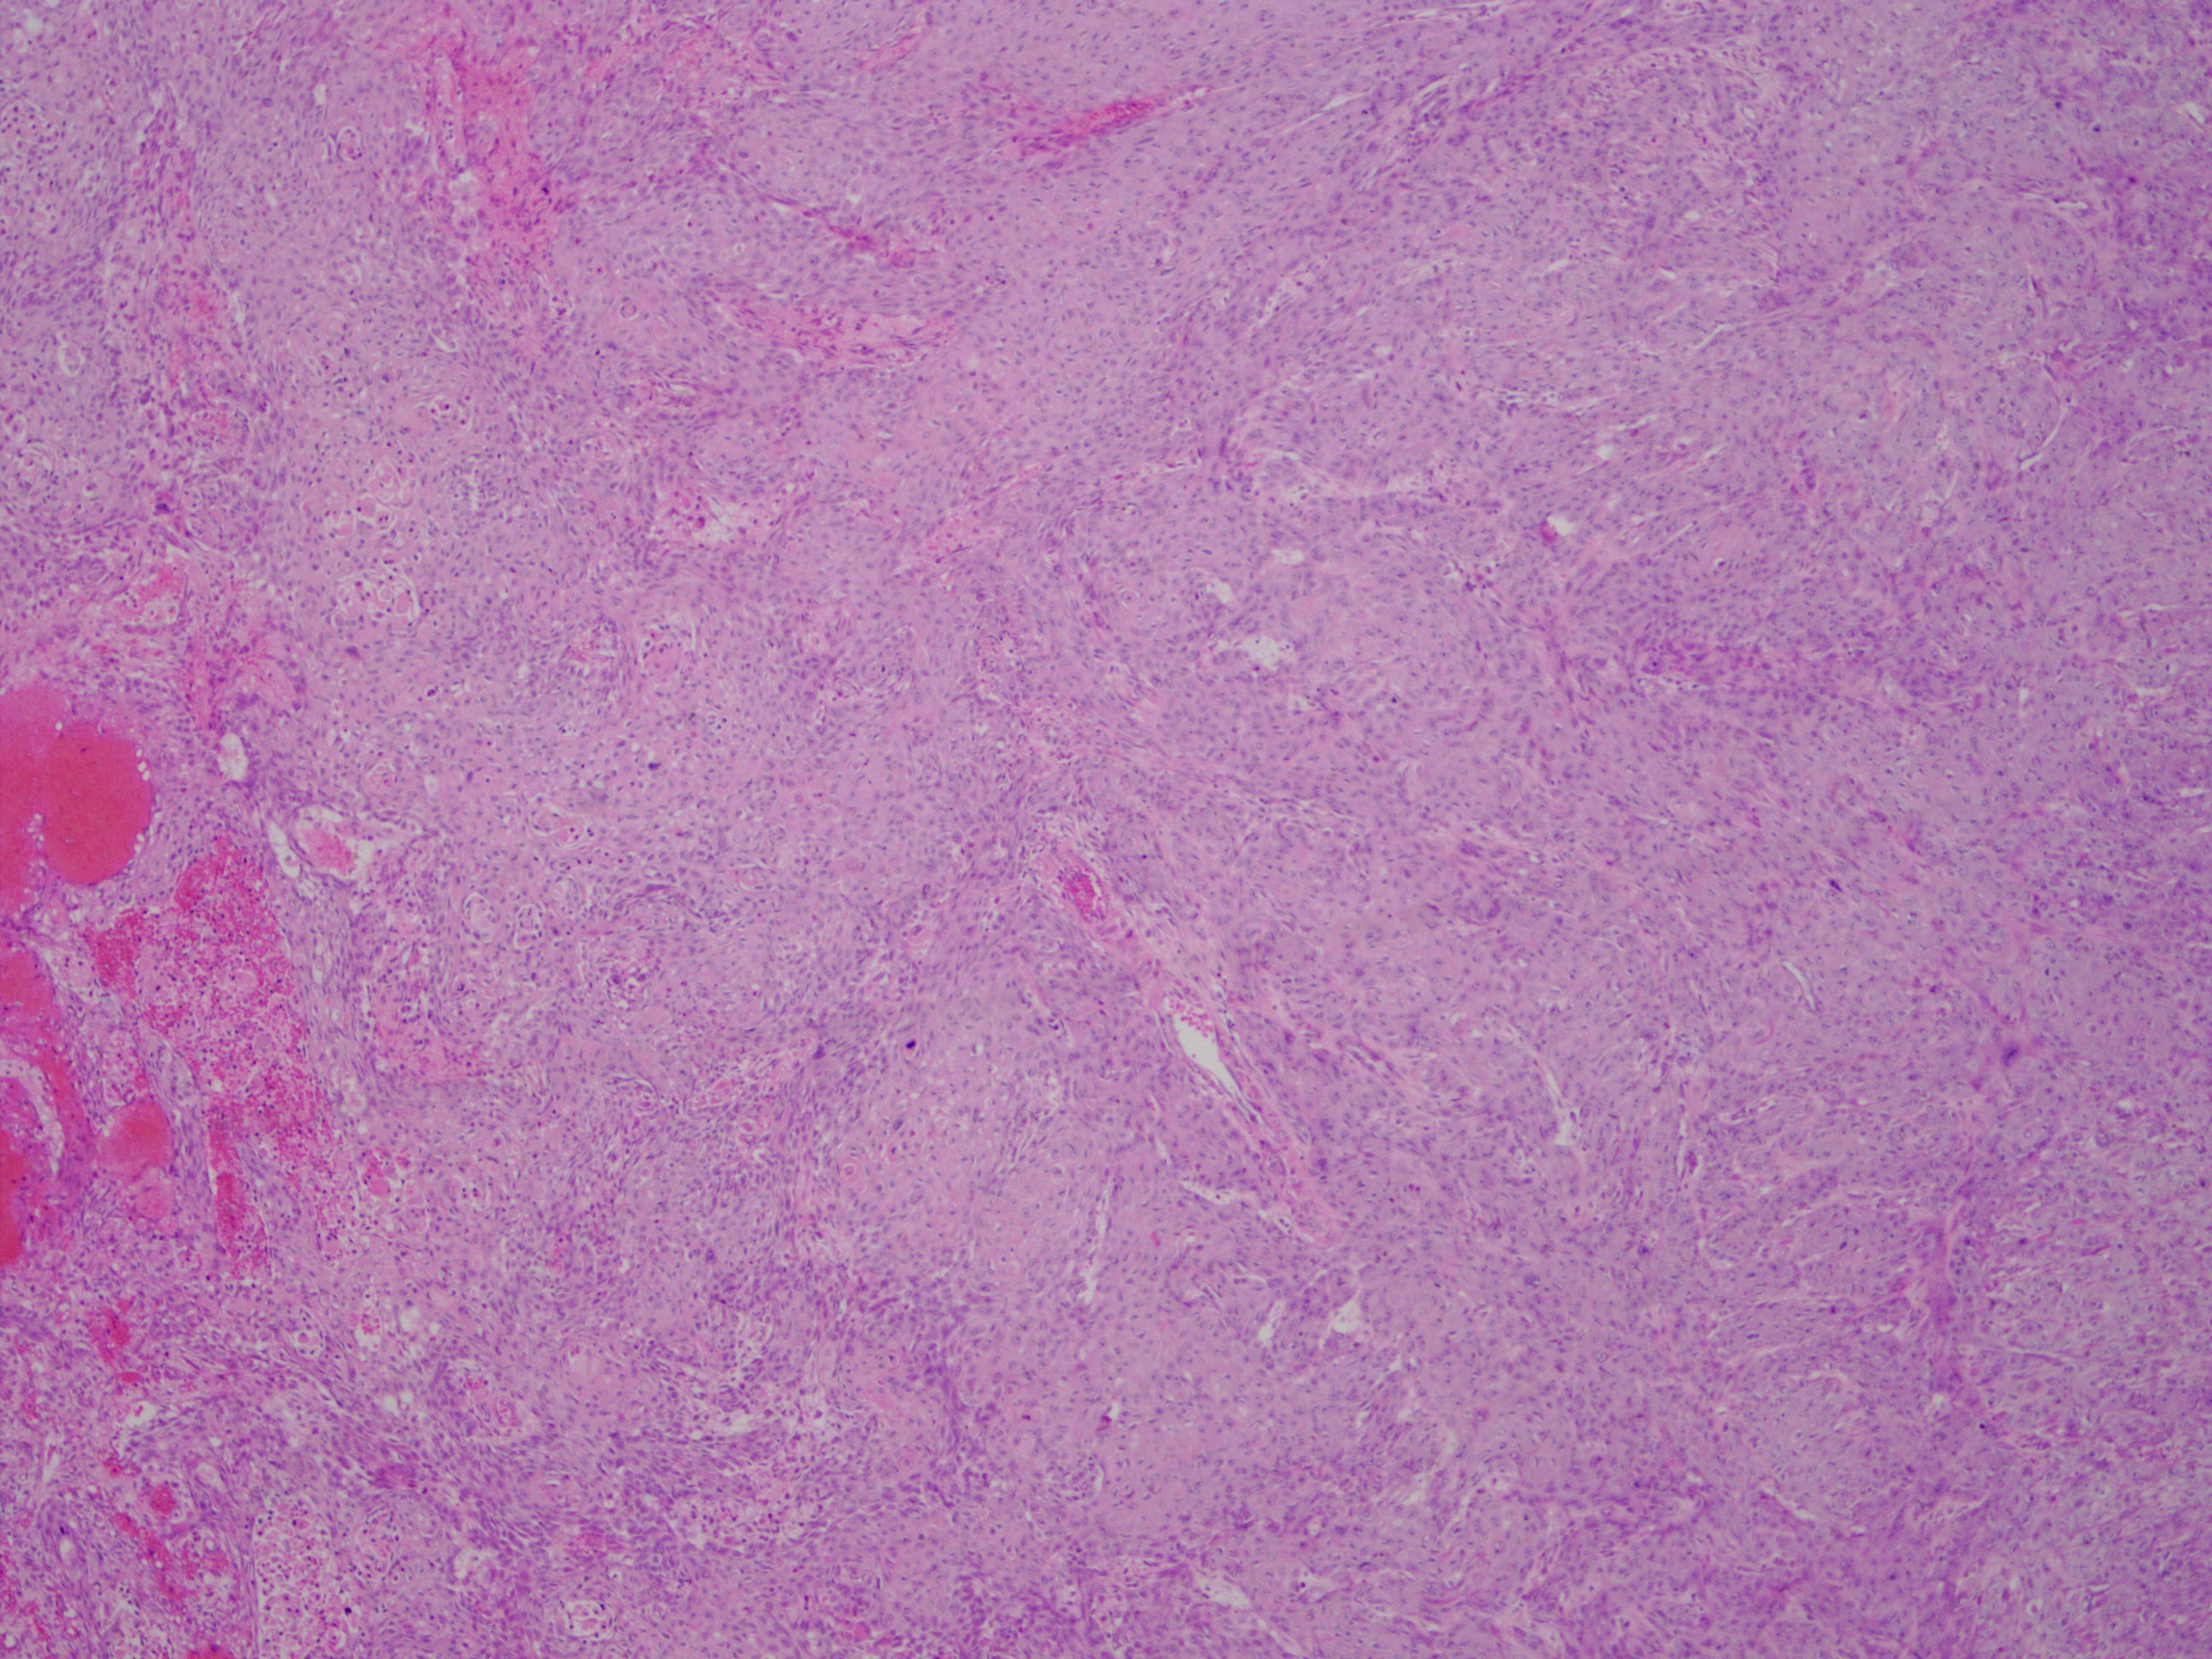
Above: original magnification ×40.
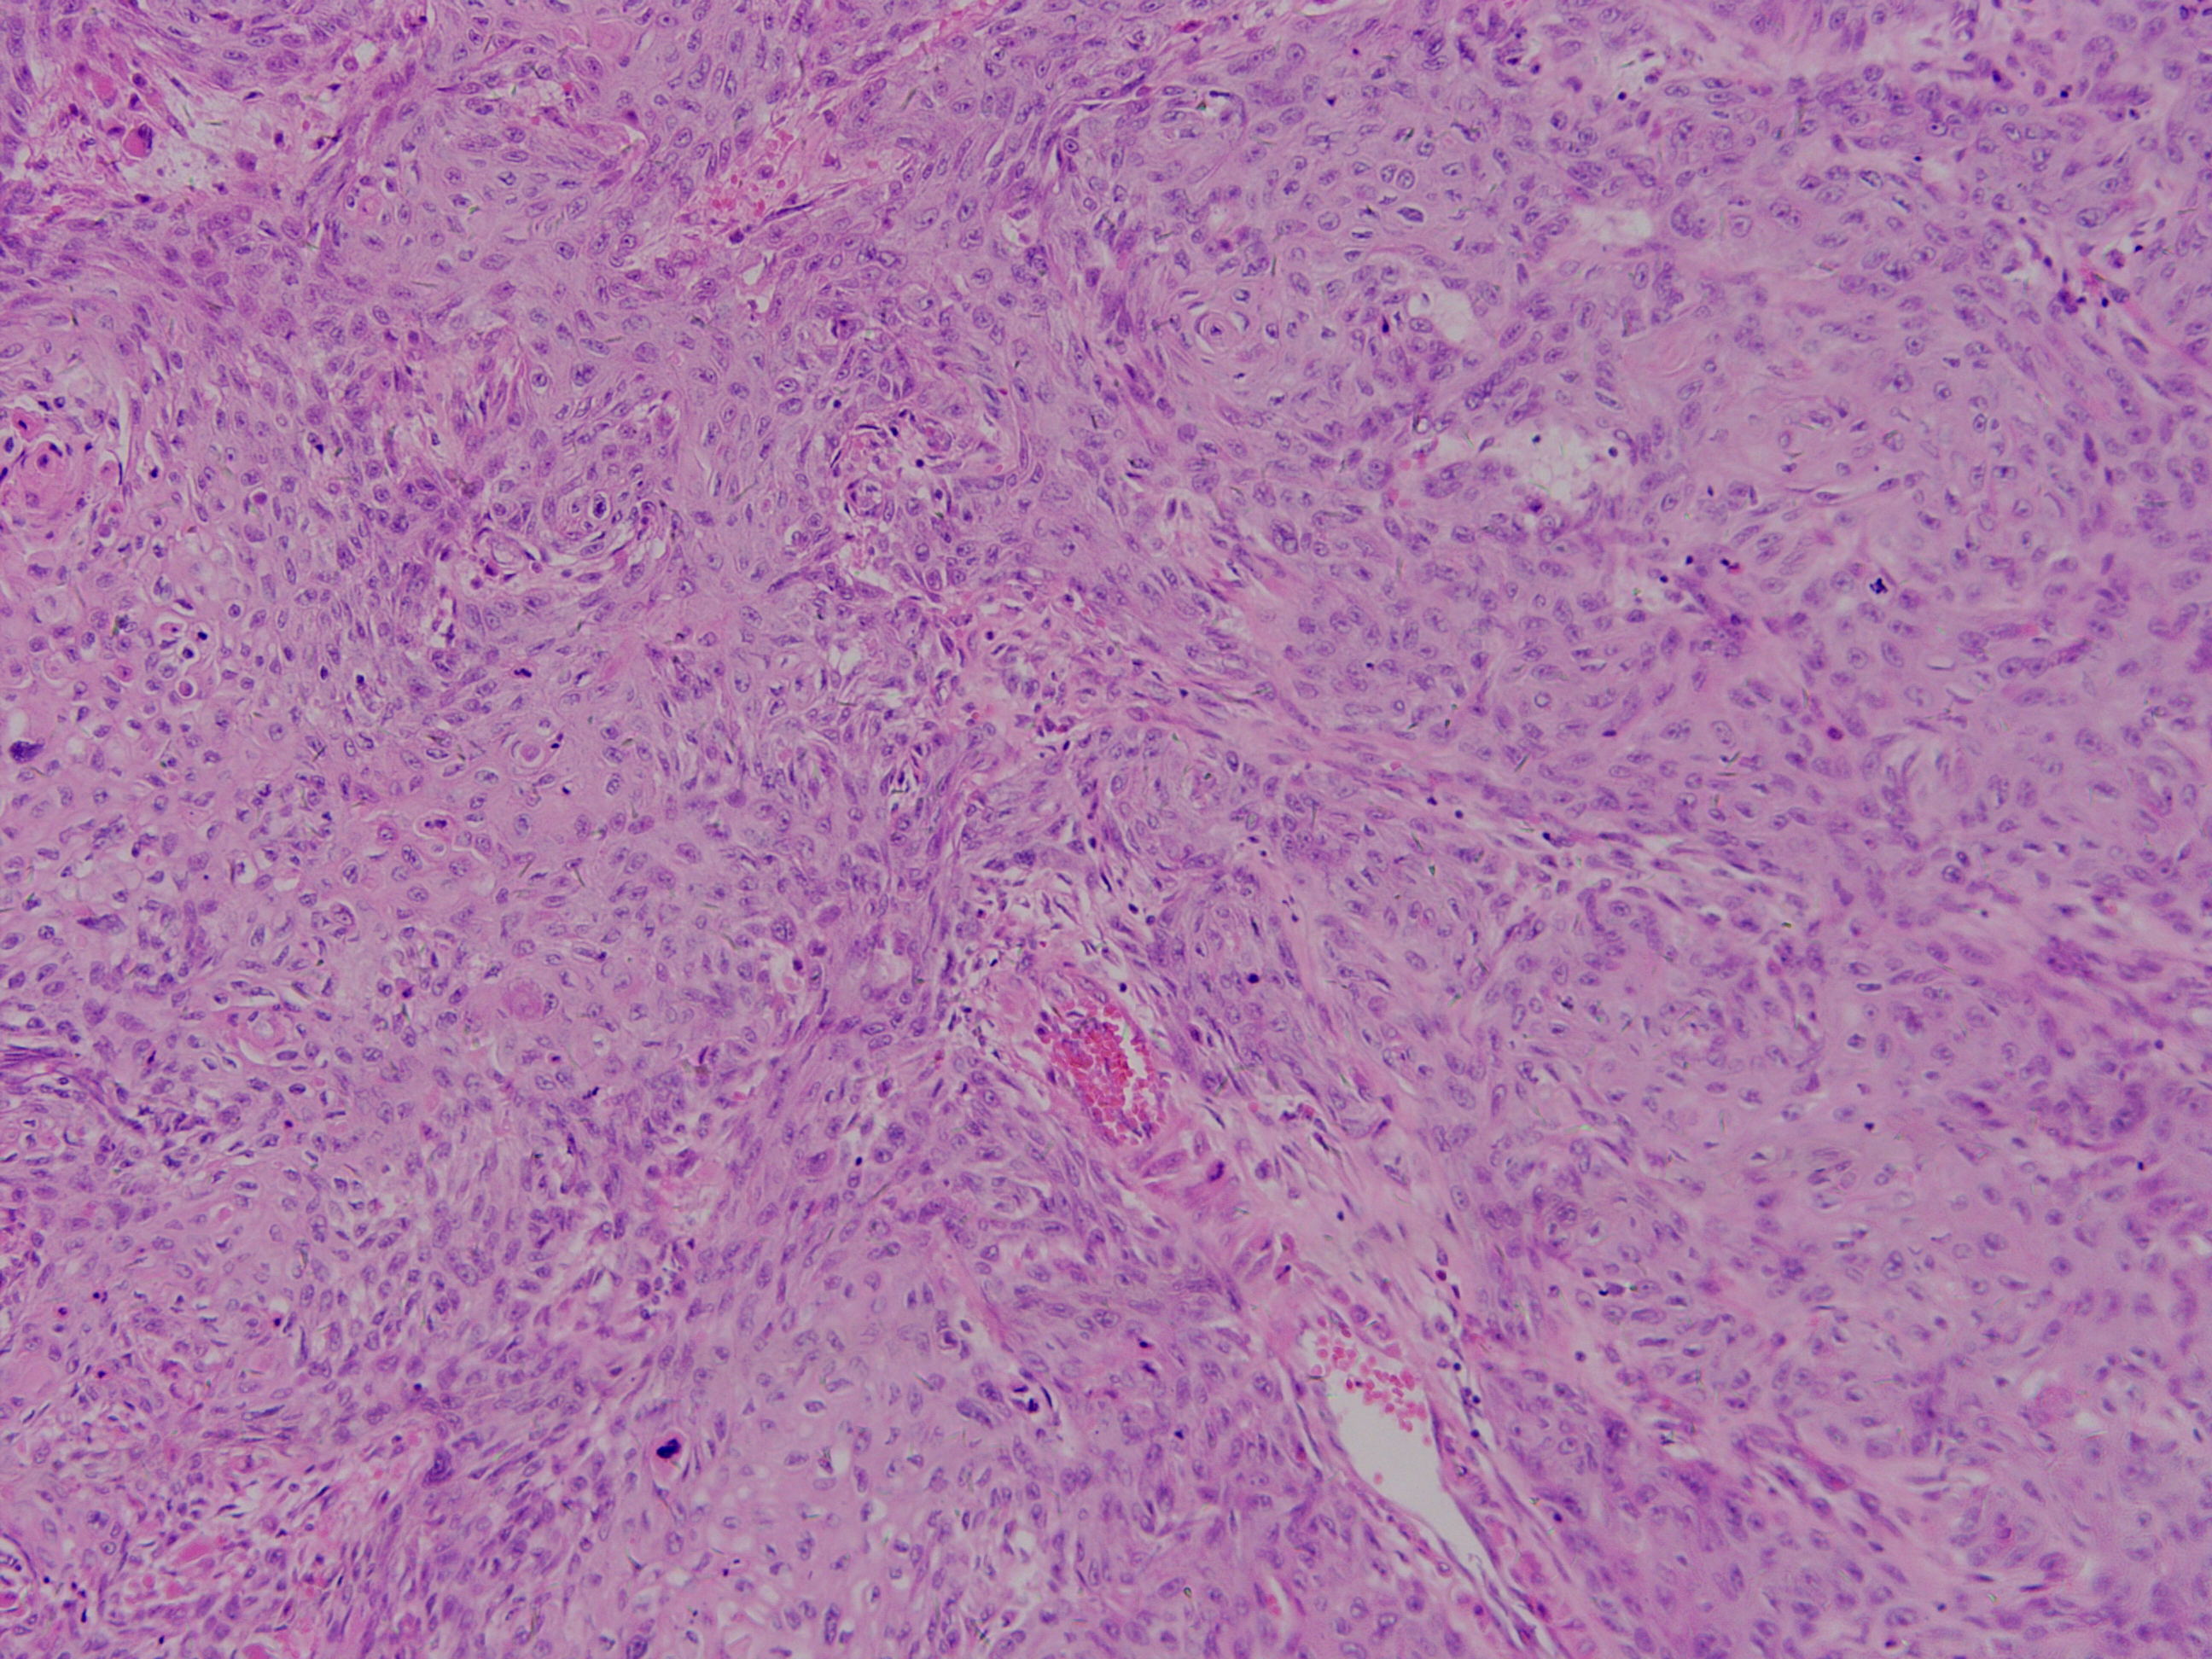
Above: original magnification ×100.
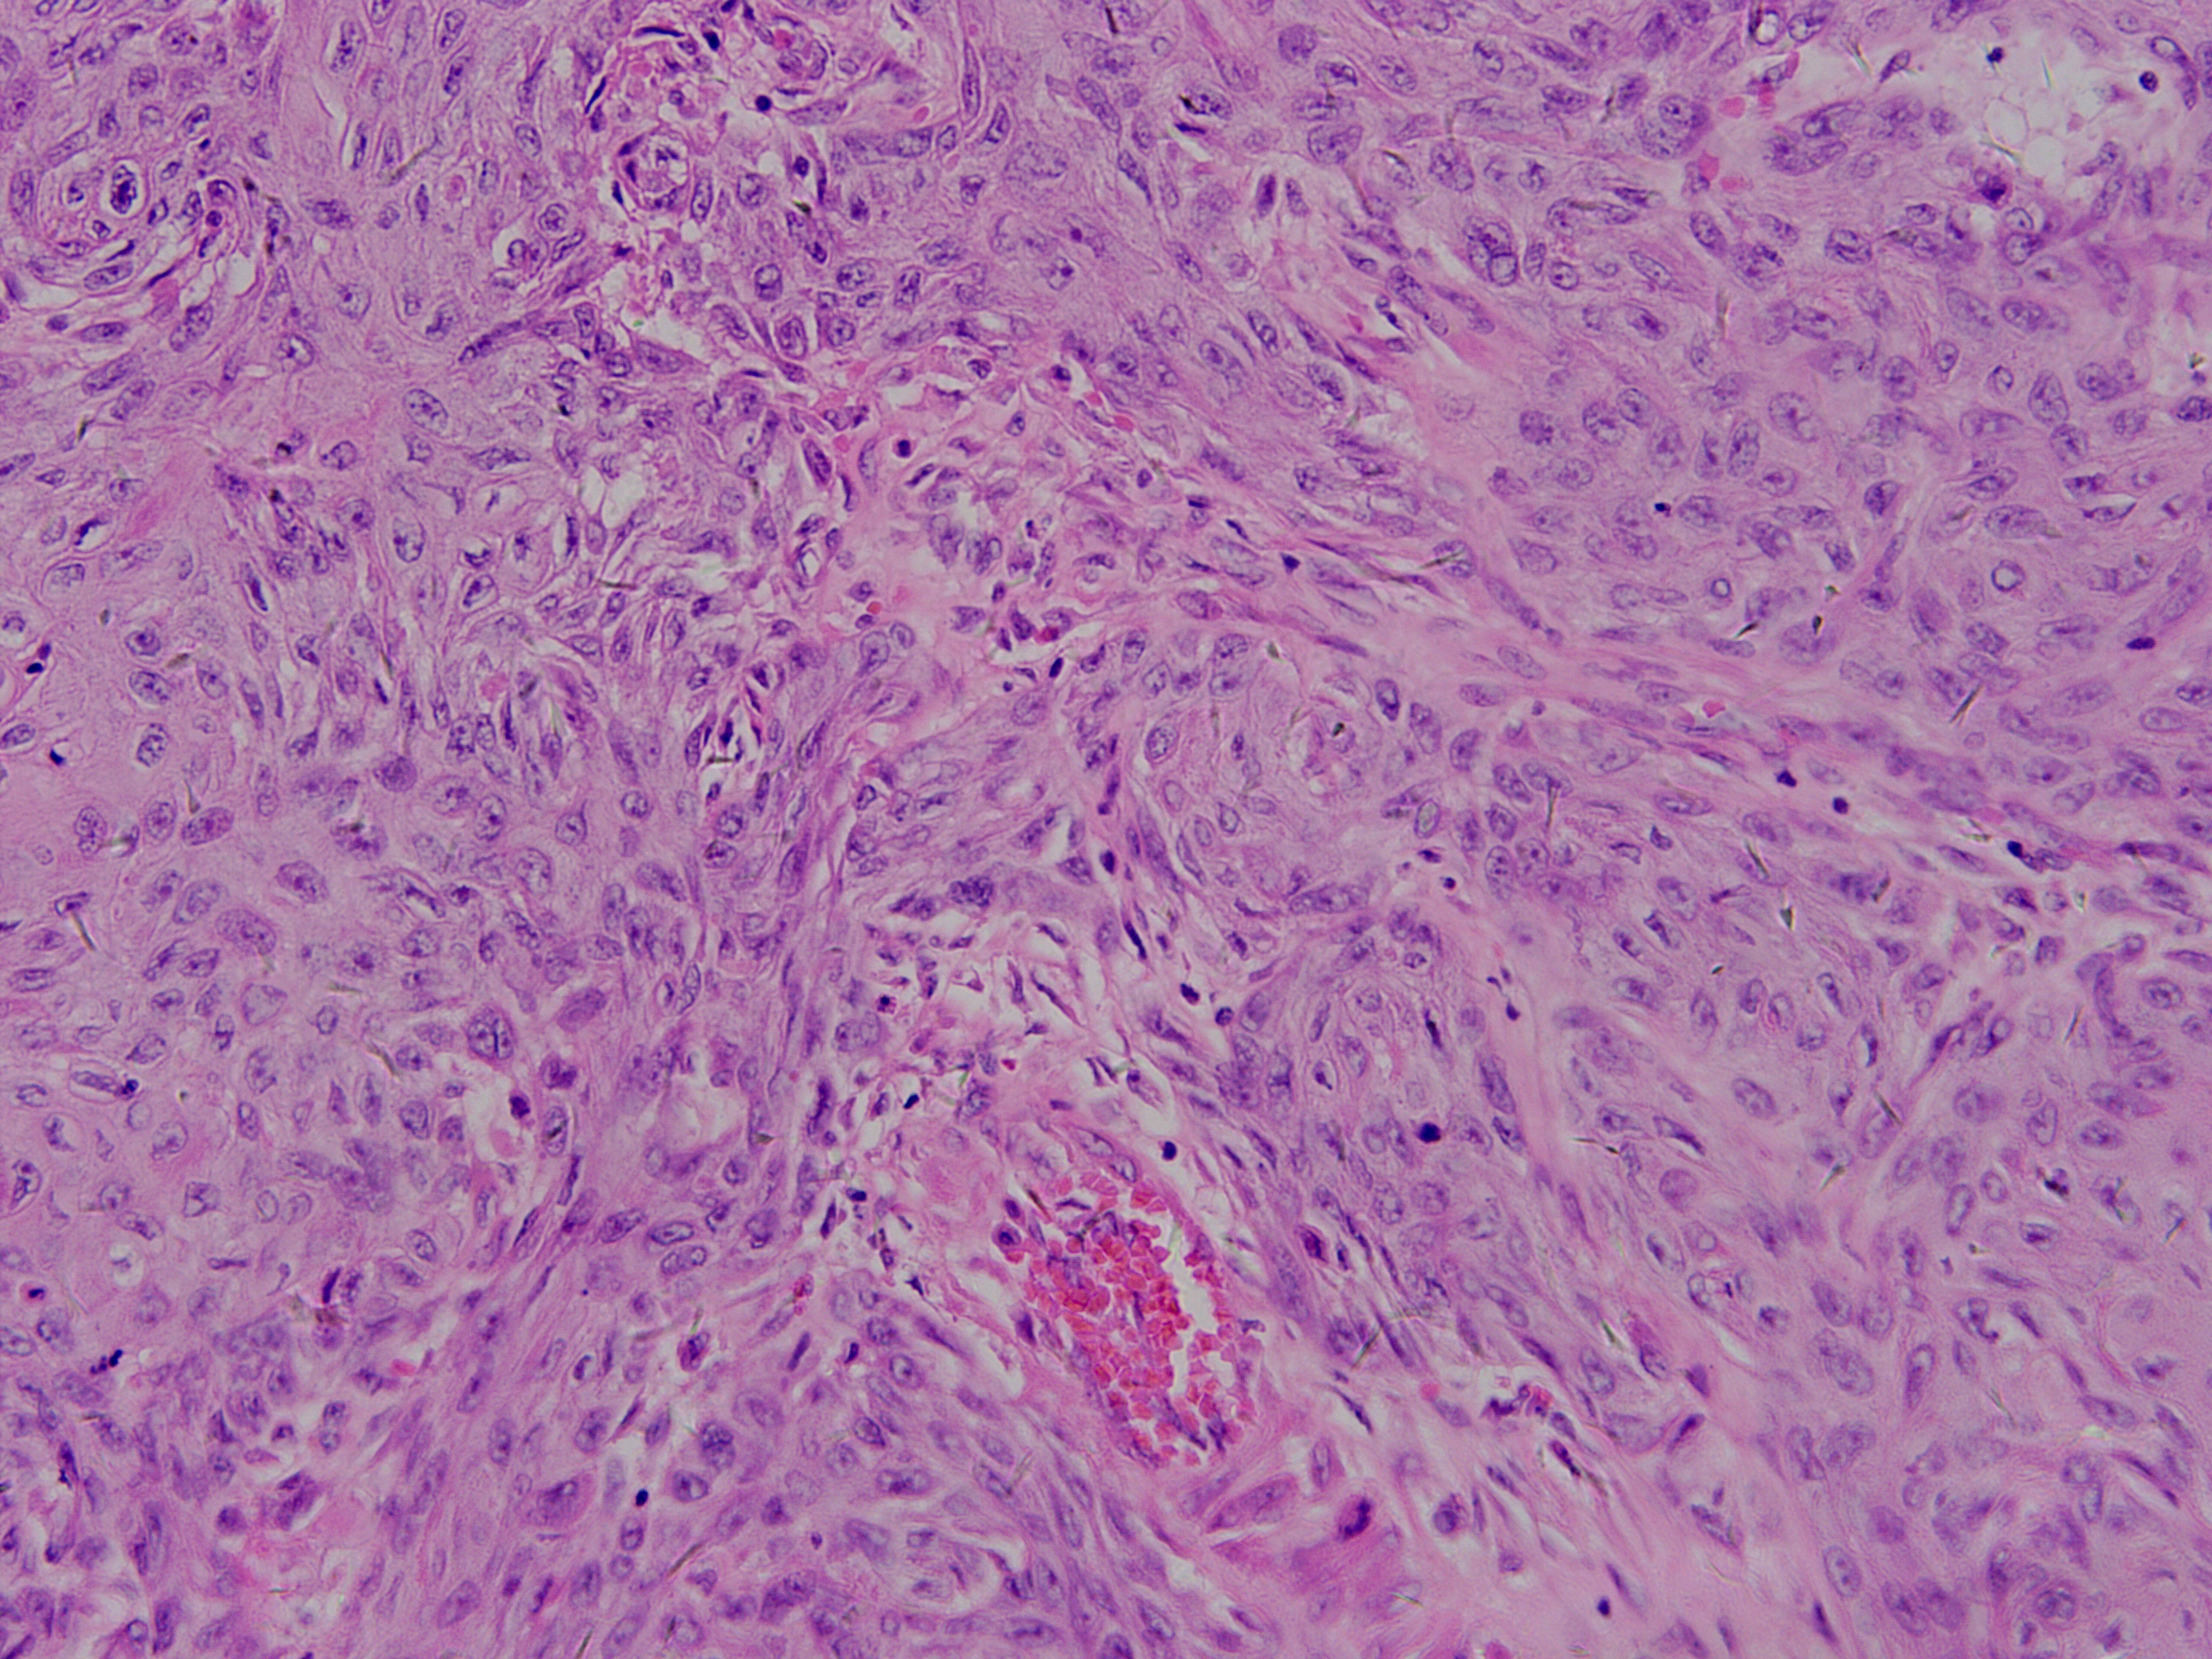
Above: original magnification ×200.
Paraffin section from the tongue, H&E: three views of one area from the center of the lesion.
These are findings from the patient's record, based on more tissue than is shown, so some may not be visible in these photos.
Diagnosis: squamous cell carcinoma
Differentiation: moderately differentiated
Perineural invasion: recorded
Vascular invasion: recorded
Regional lymph node metastasis: recorded
Surgical margin: involved by tumor